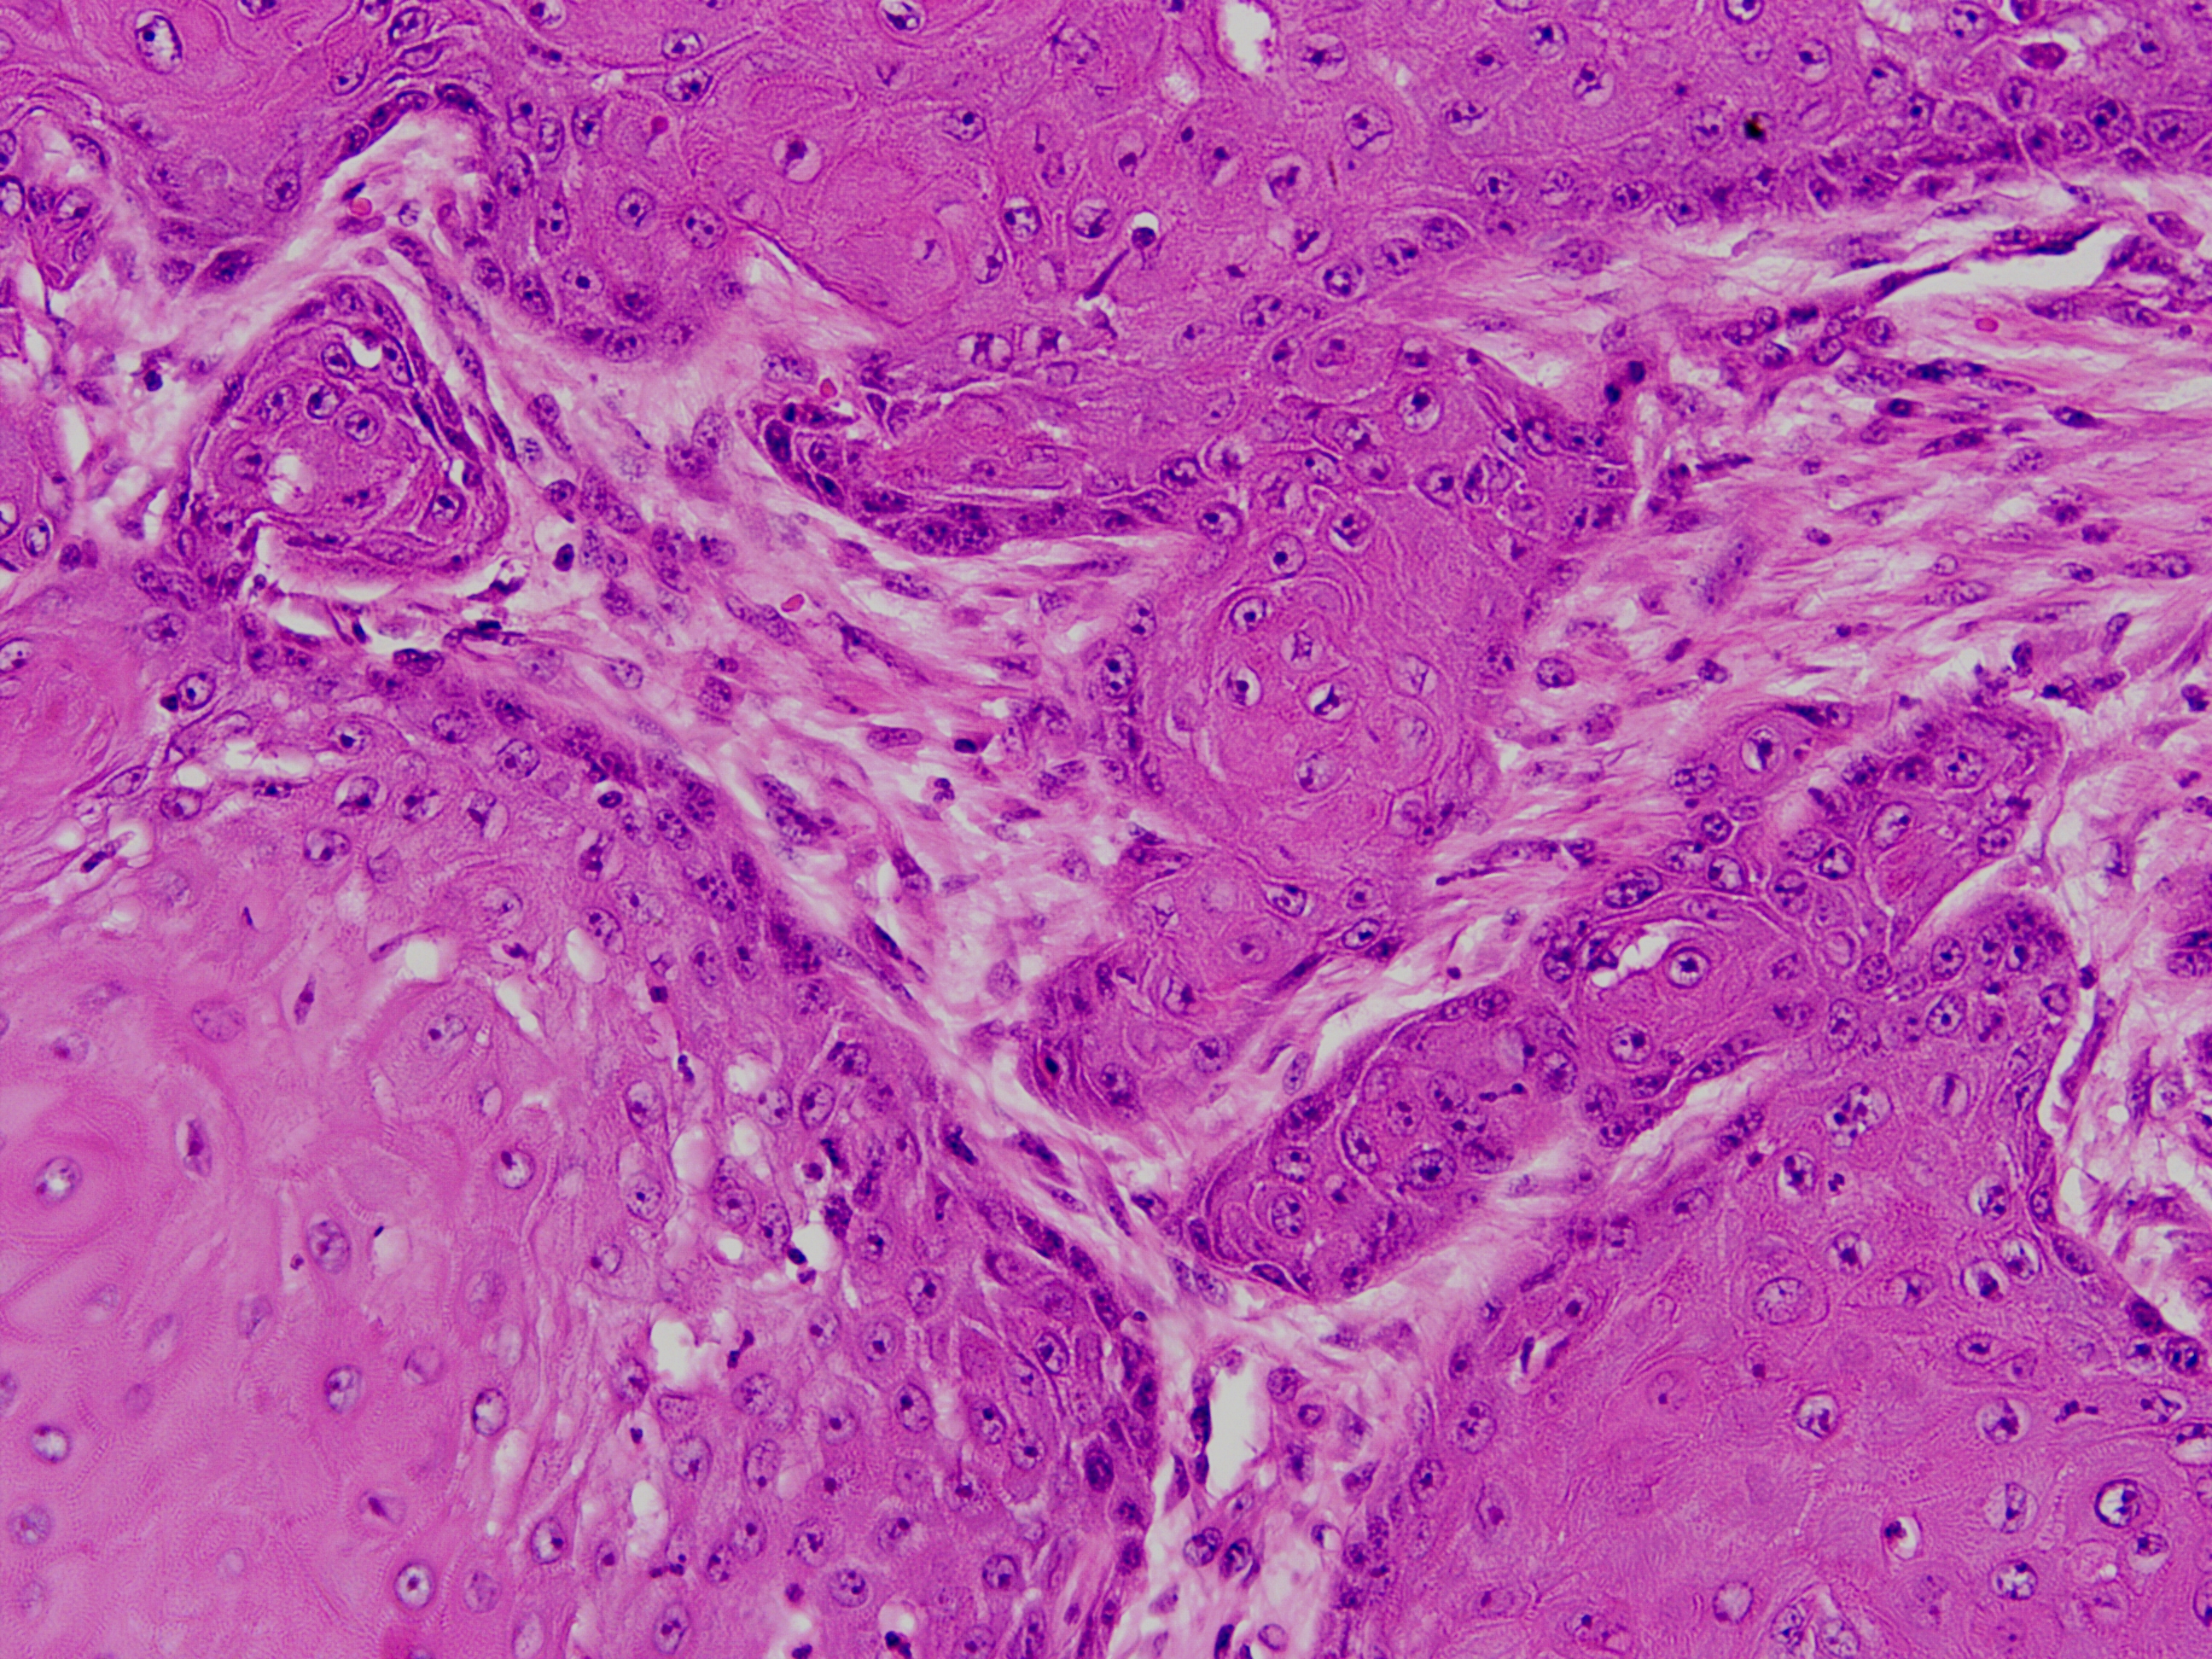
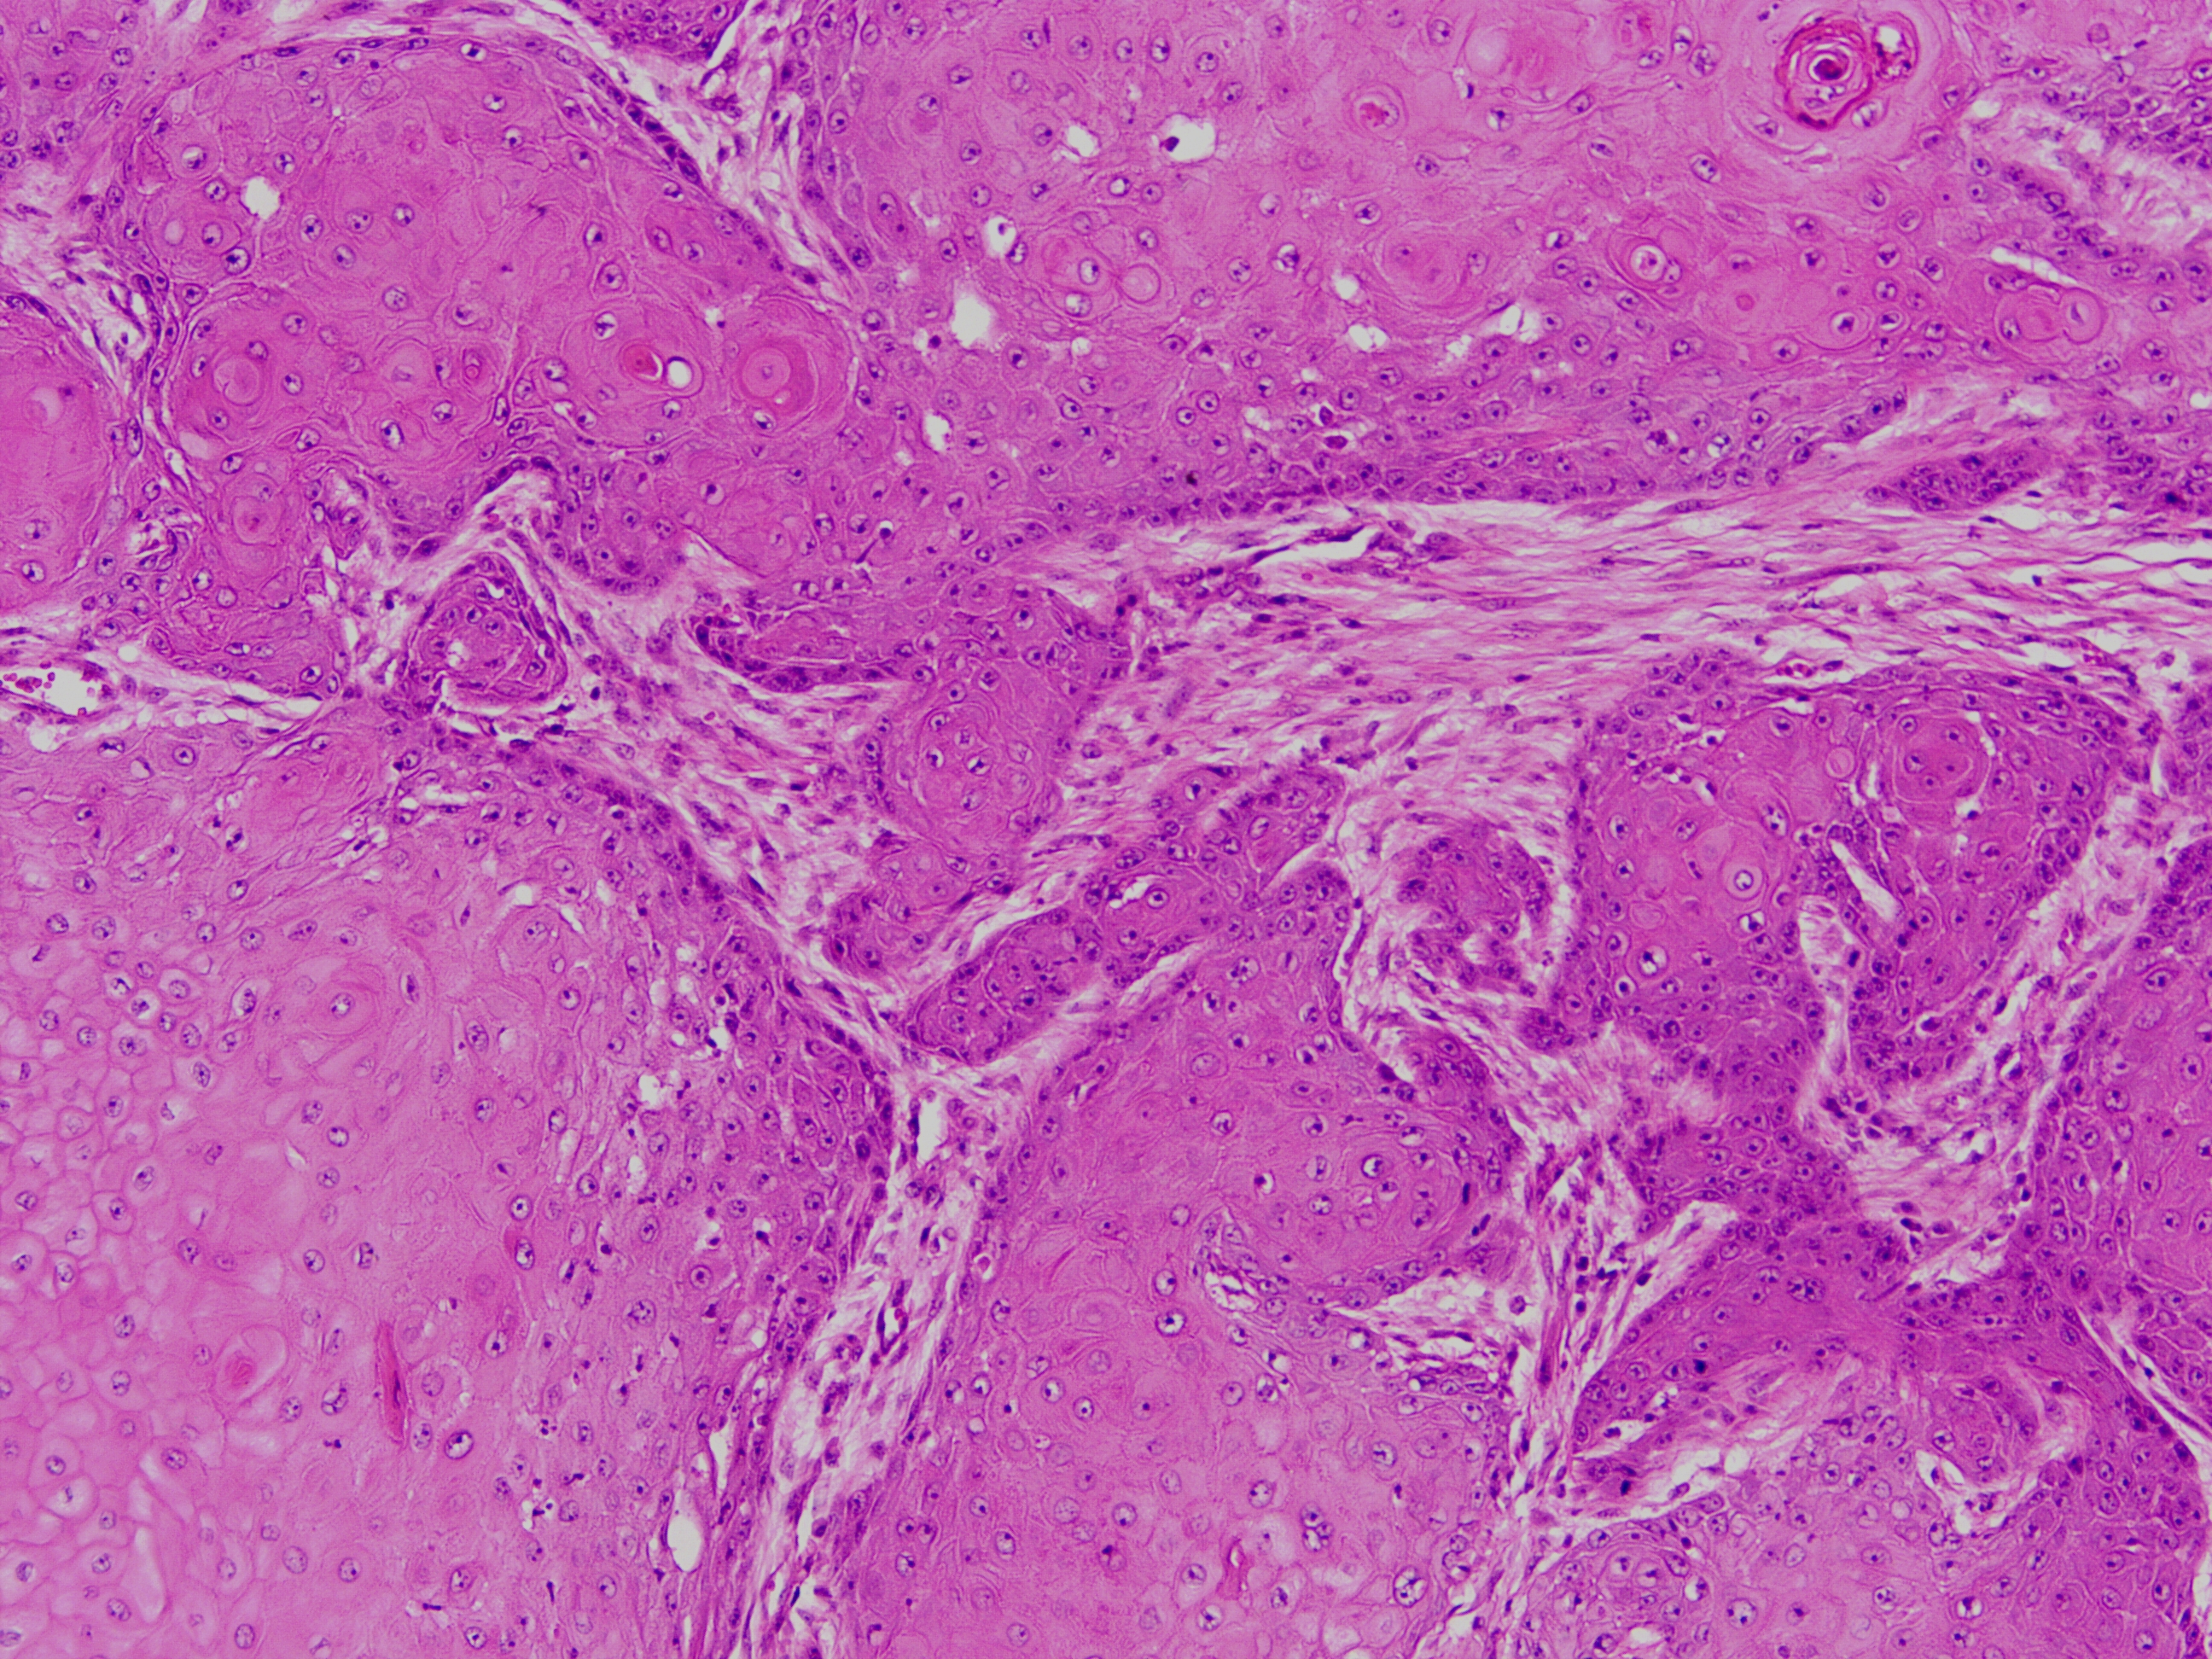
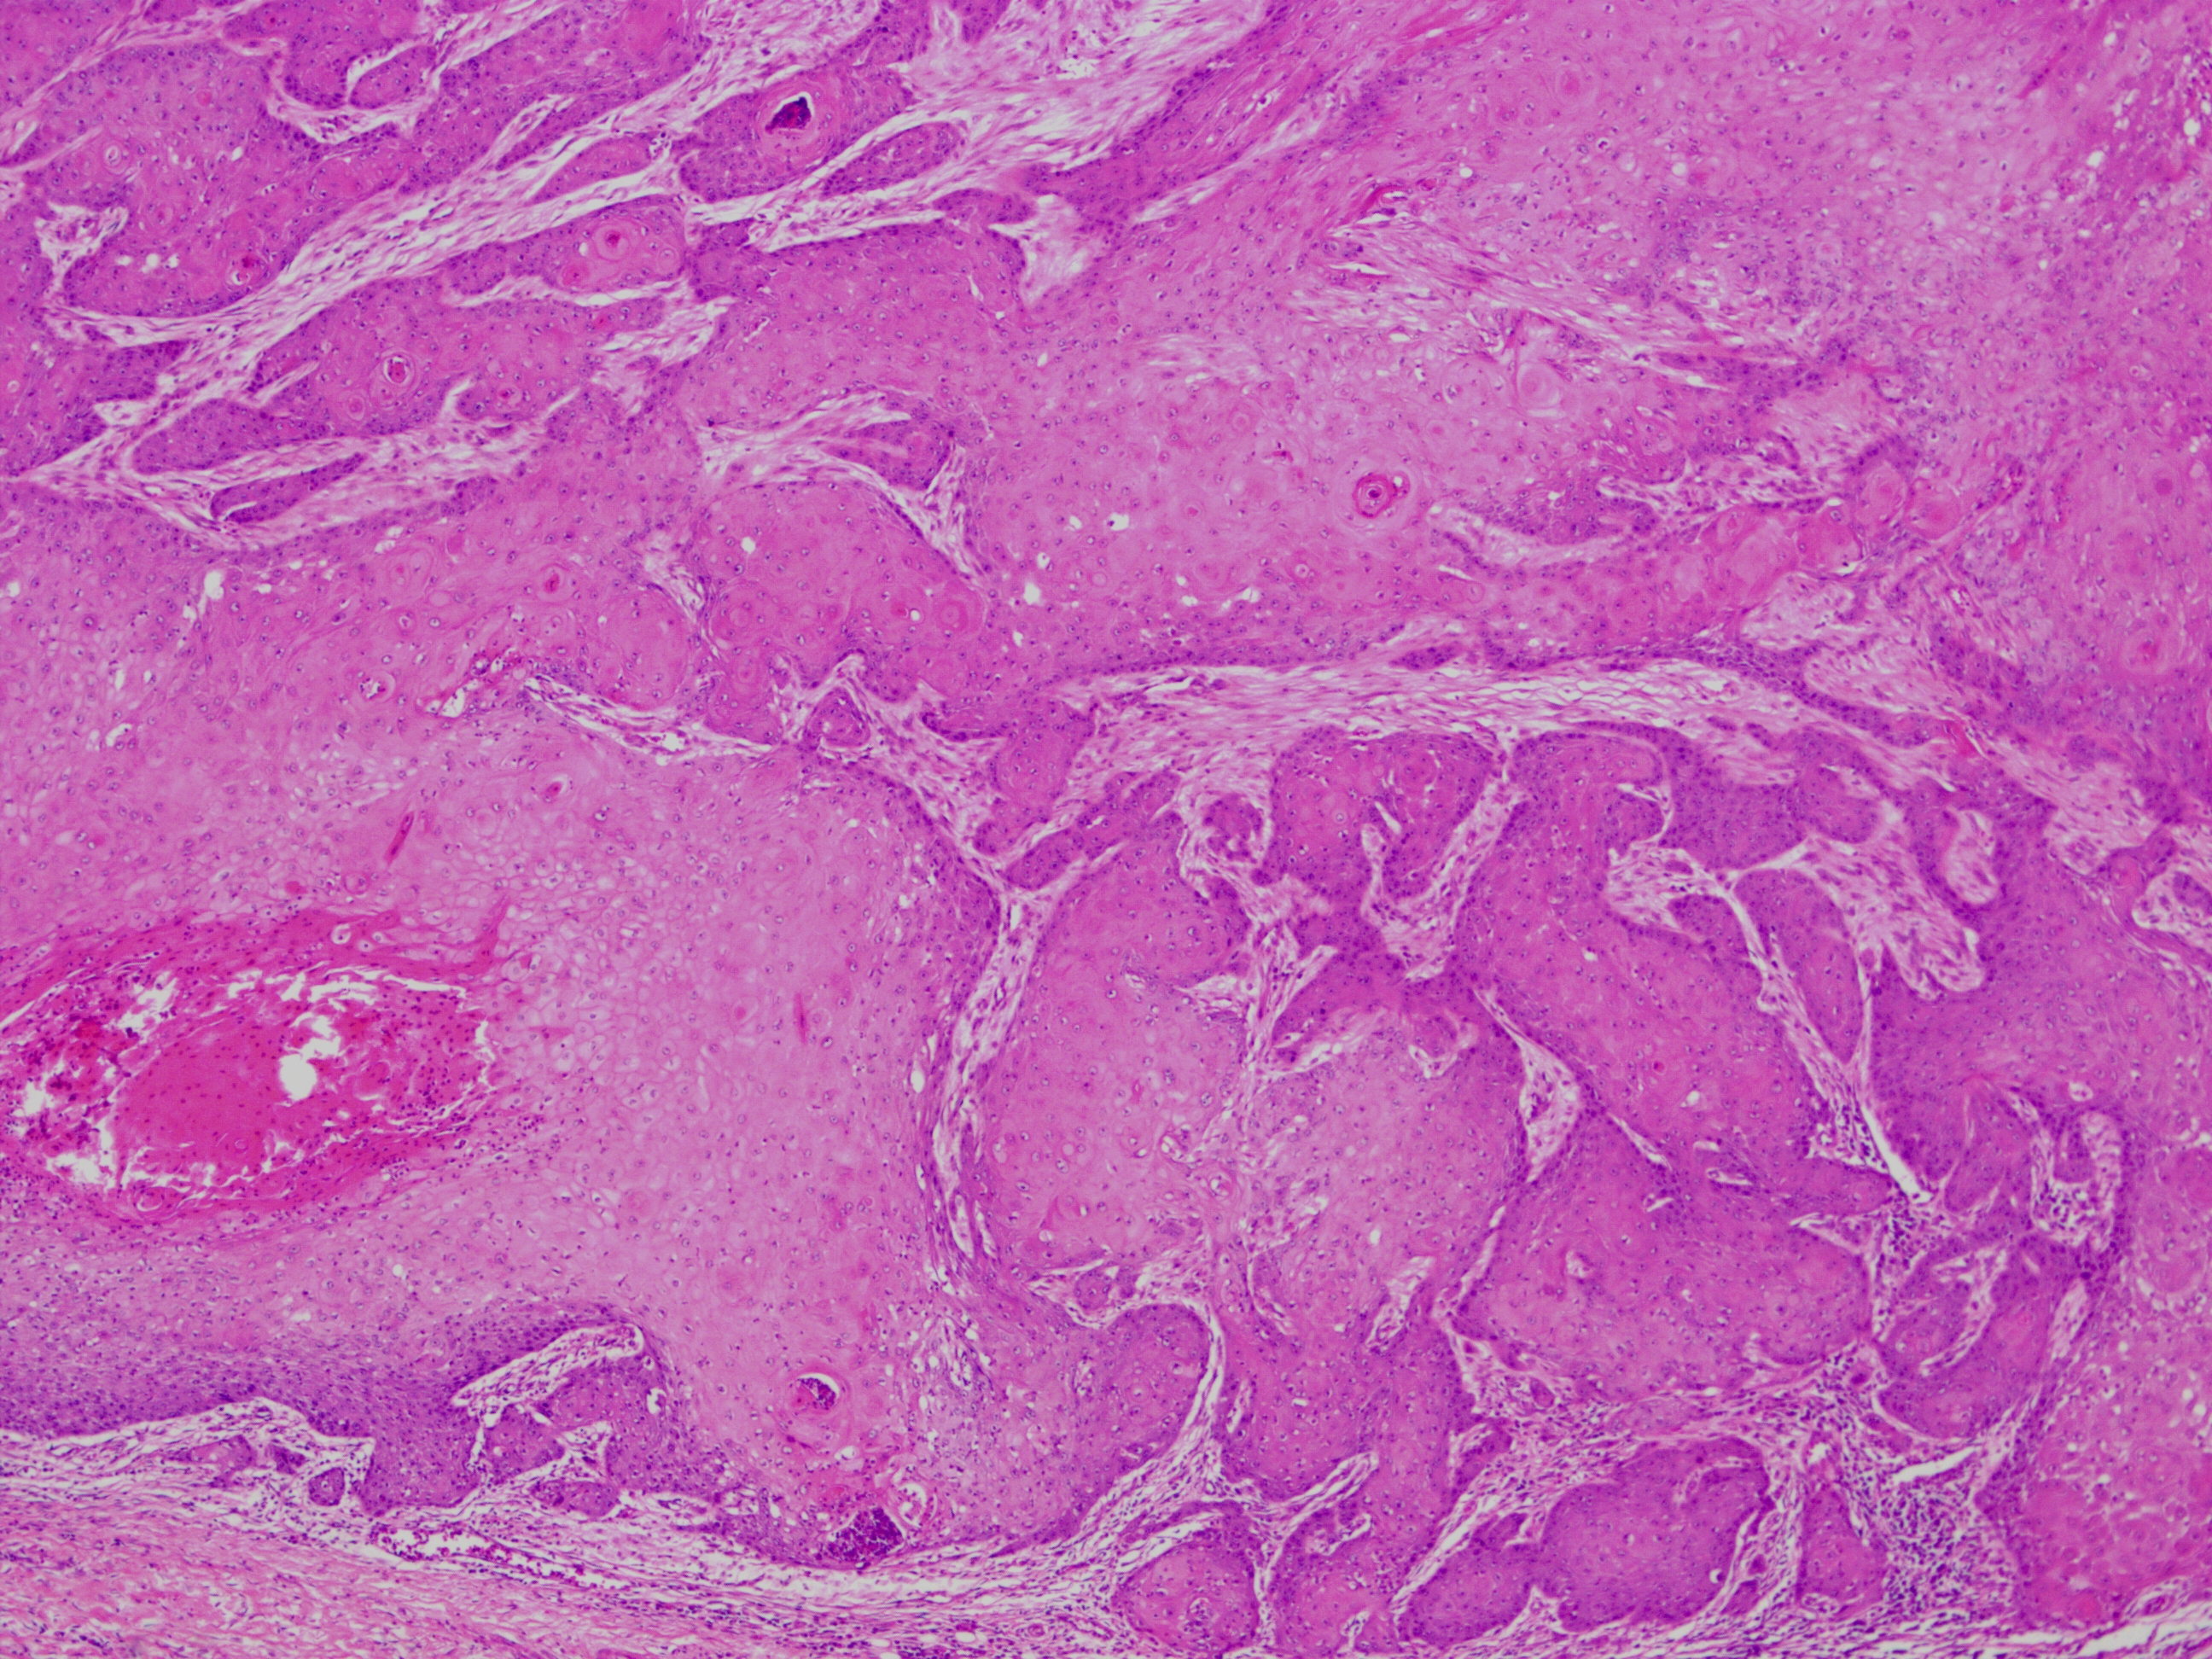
H&E section from the gingiva or jaw showing the central part of the tumor at original magnifications of x200, x100 and x40, in that order.
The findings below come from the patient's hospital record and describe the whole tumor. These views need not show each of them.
Pathology gave a diagnosis of squamous cell carcinoma (SCC), well differentiated. The record does not list perineural invasion (PNI), intravascular tumor emboli or regional lymph node metastasis. The surgical margin was recorded as clear of tumor.